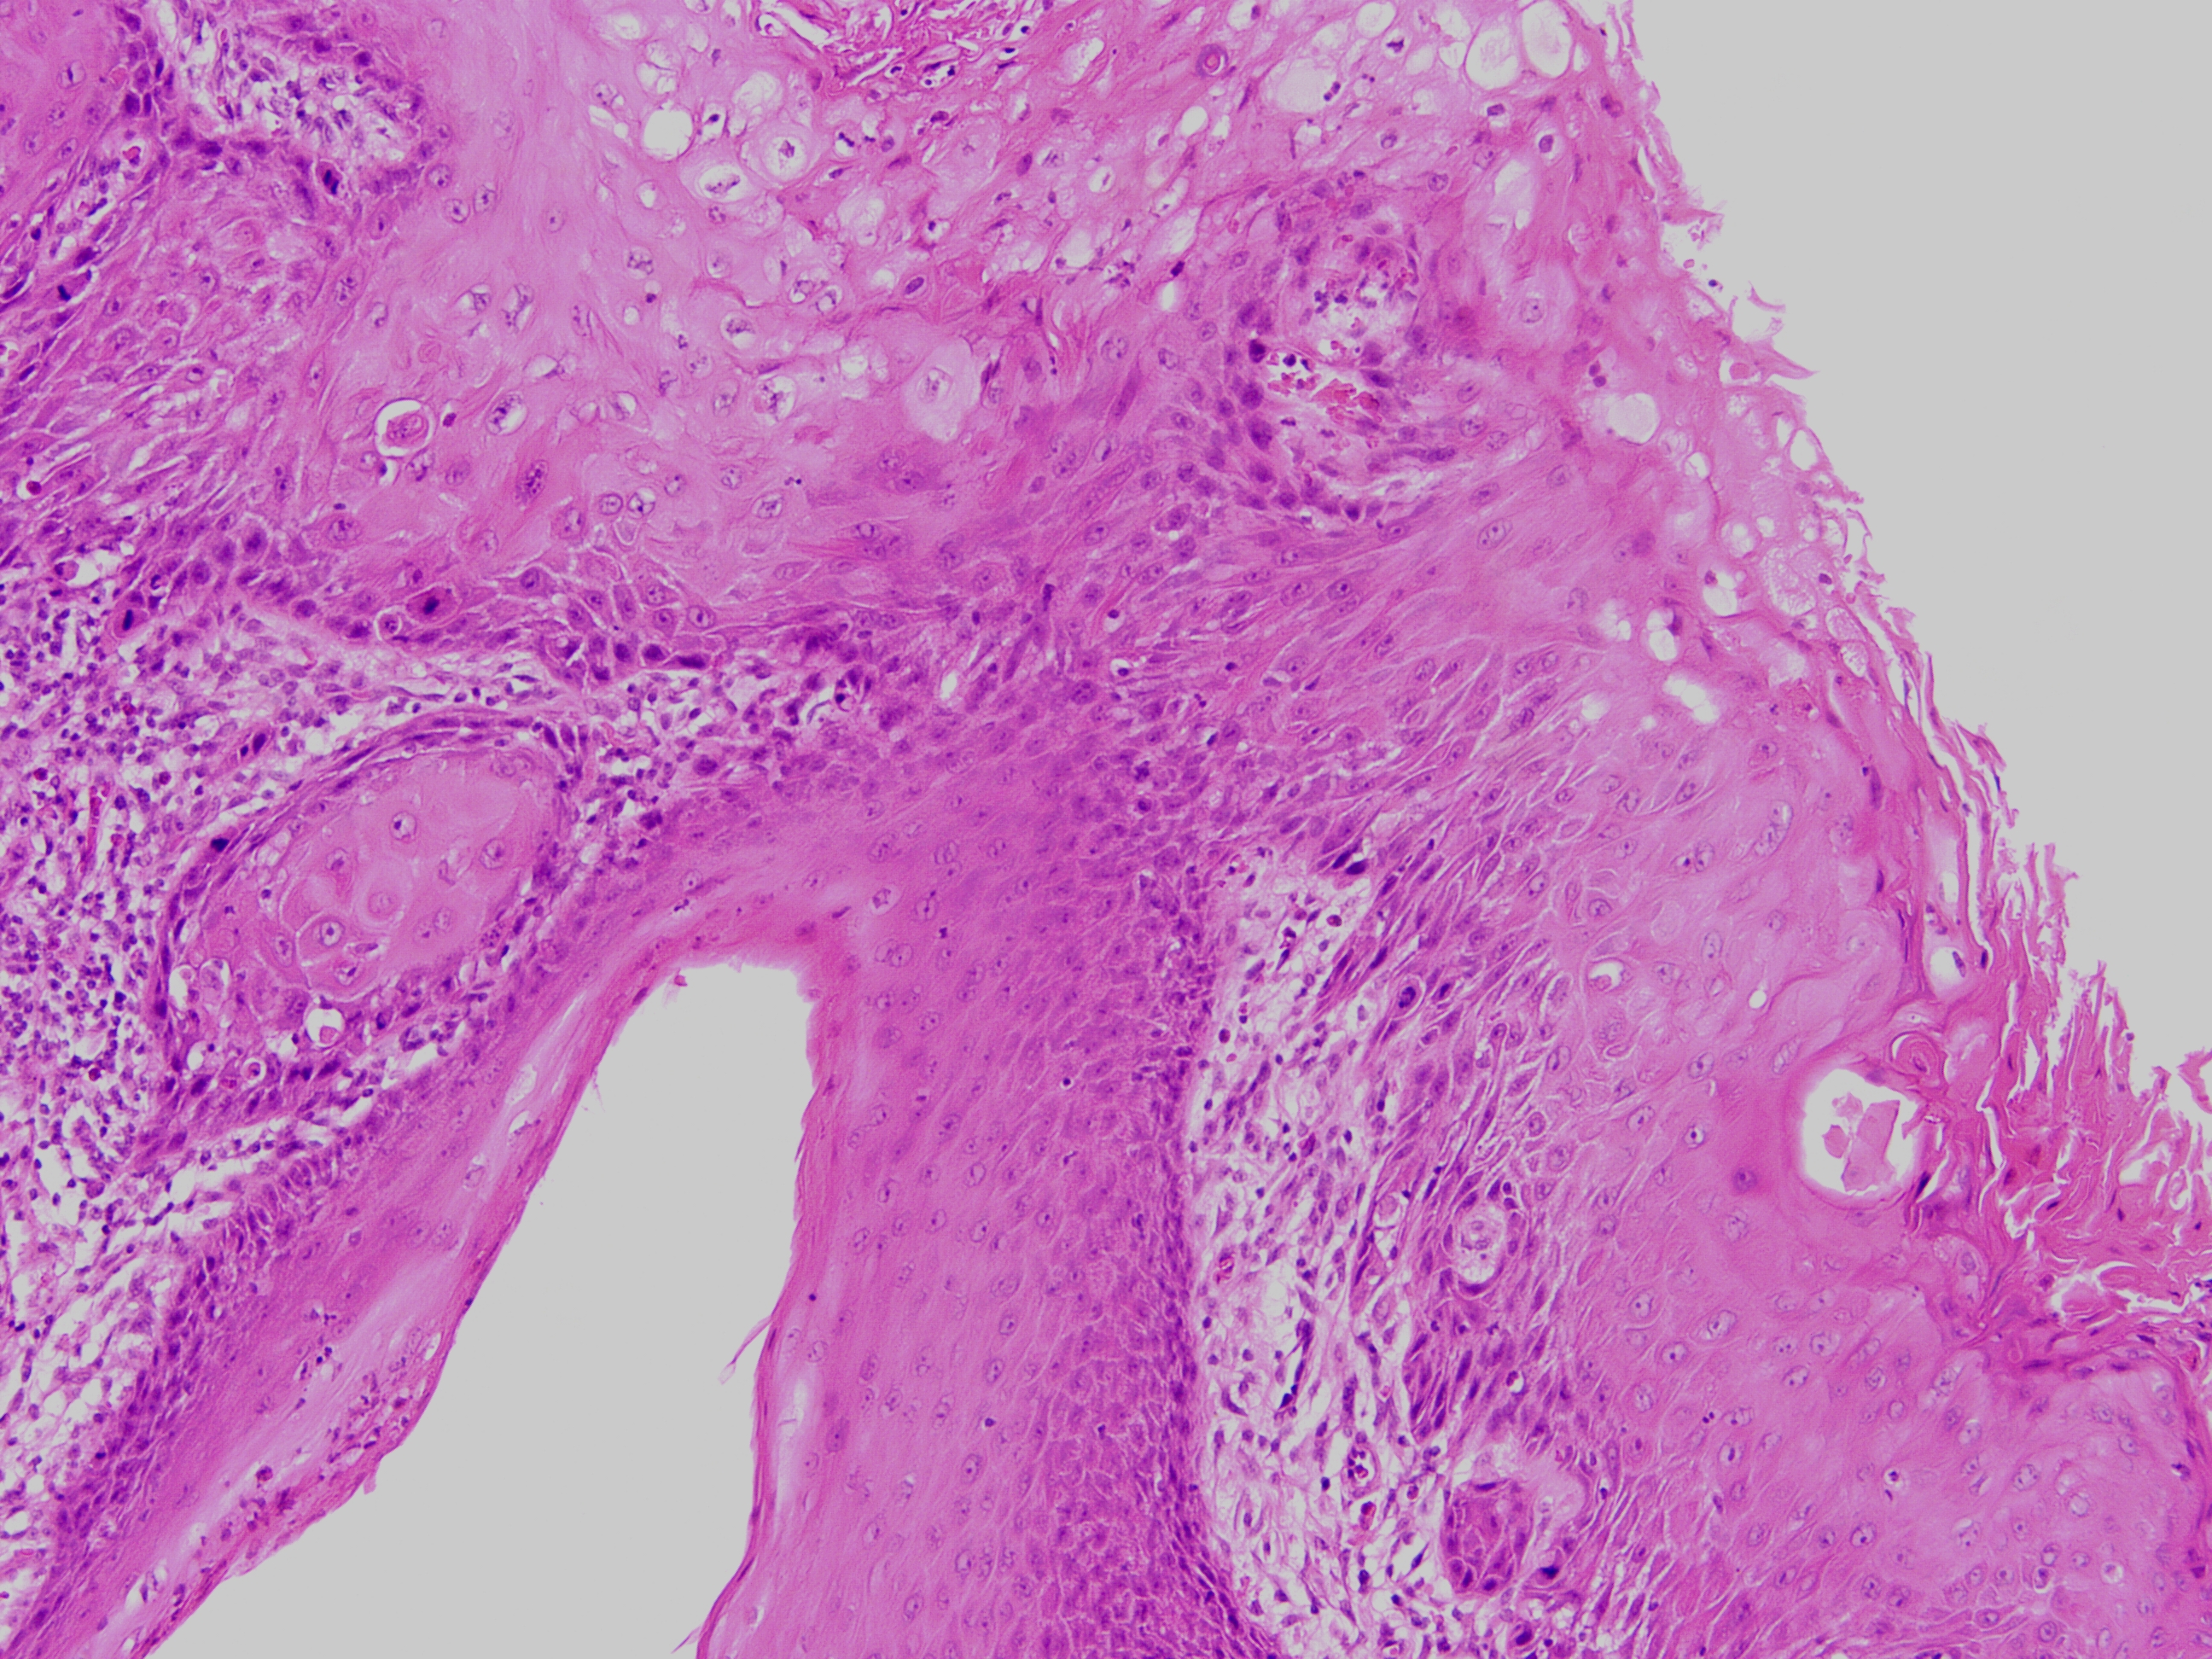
(H&E, total magnification 100×)
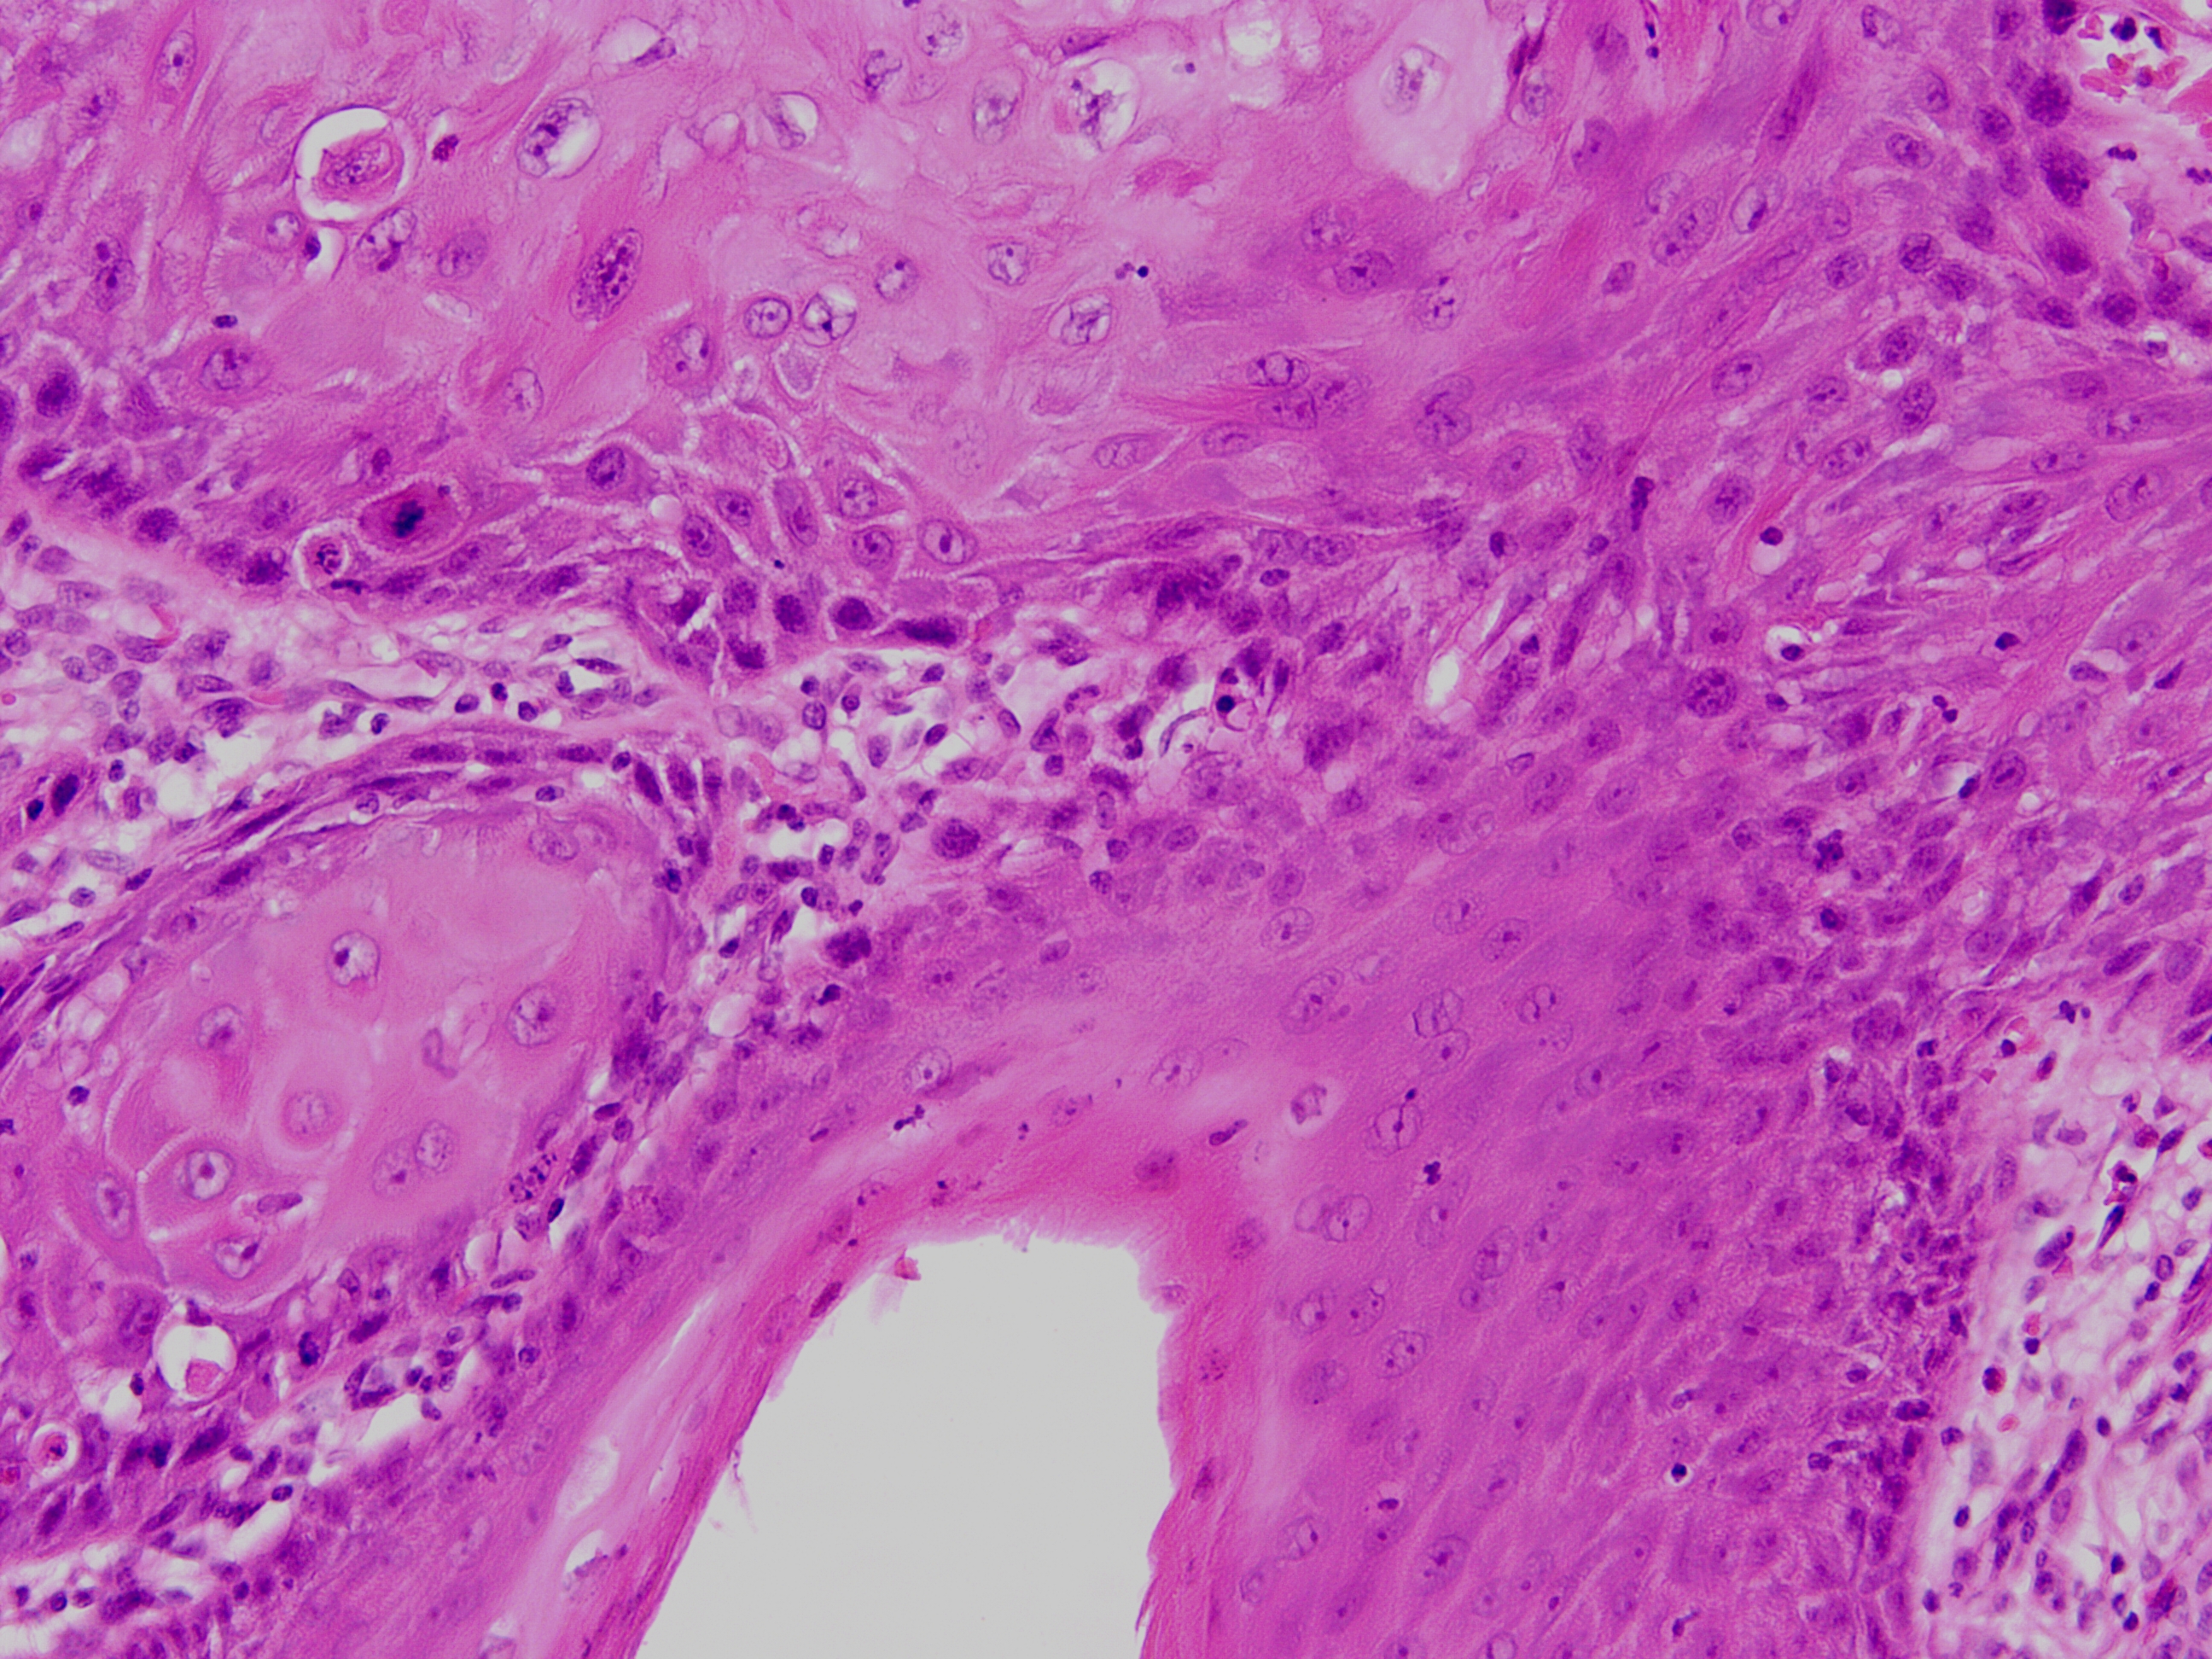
(H&E, total magnification 200×)
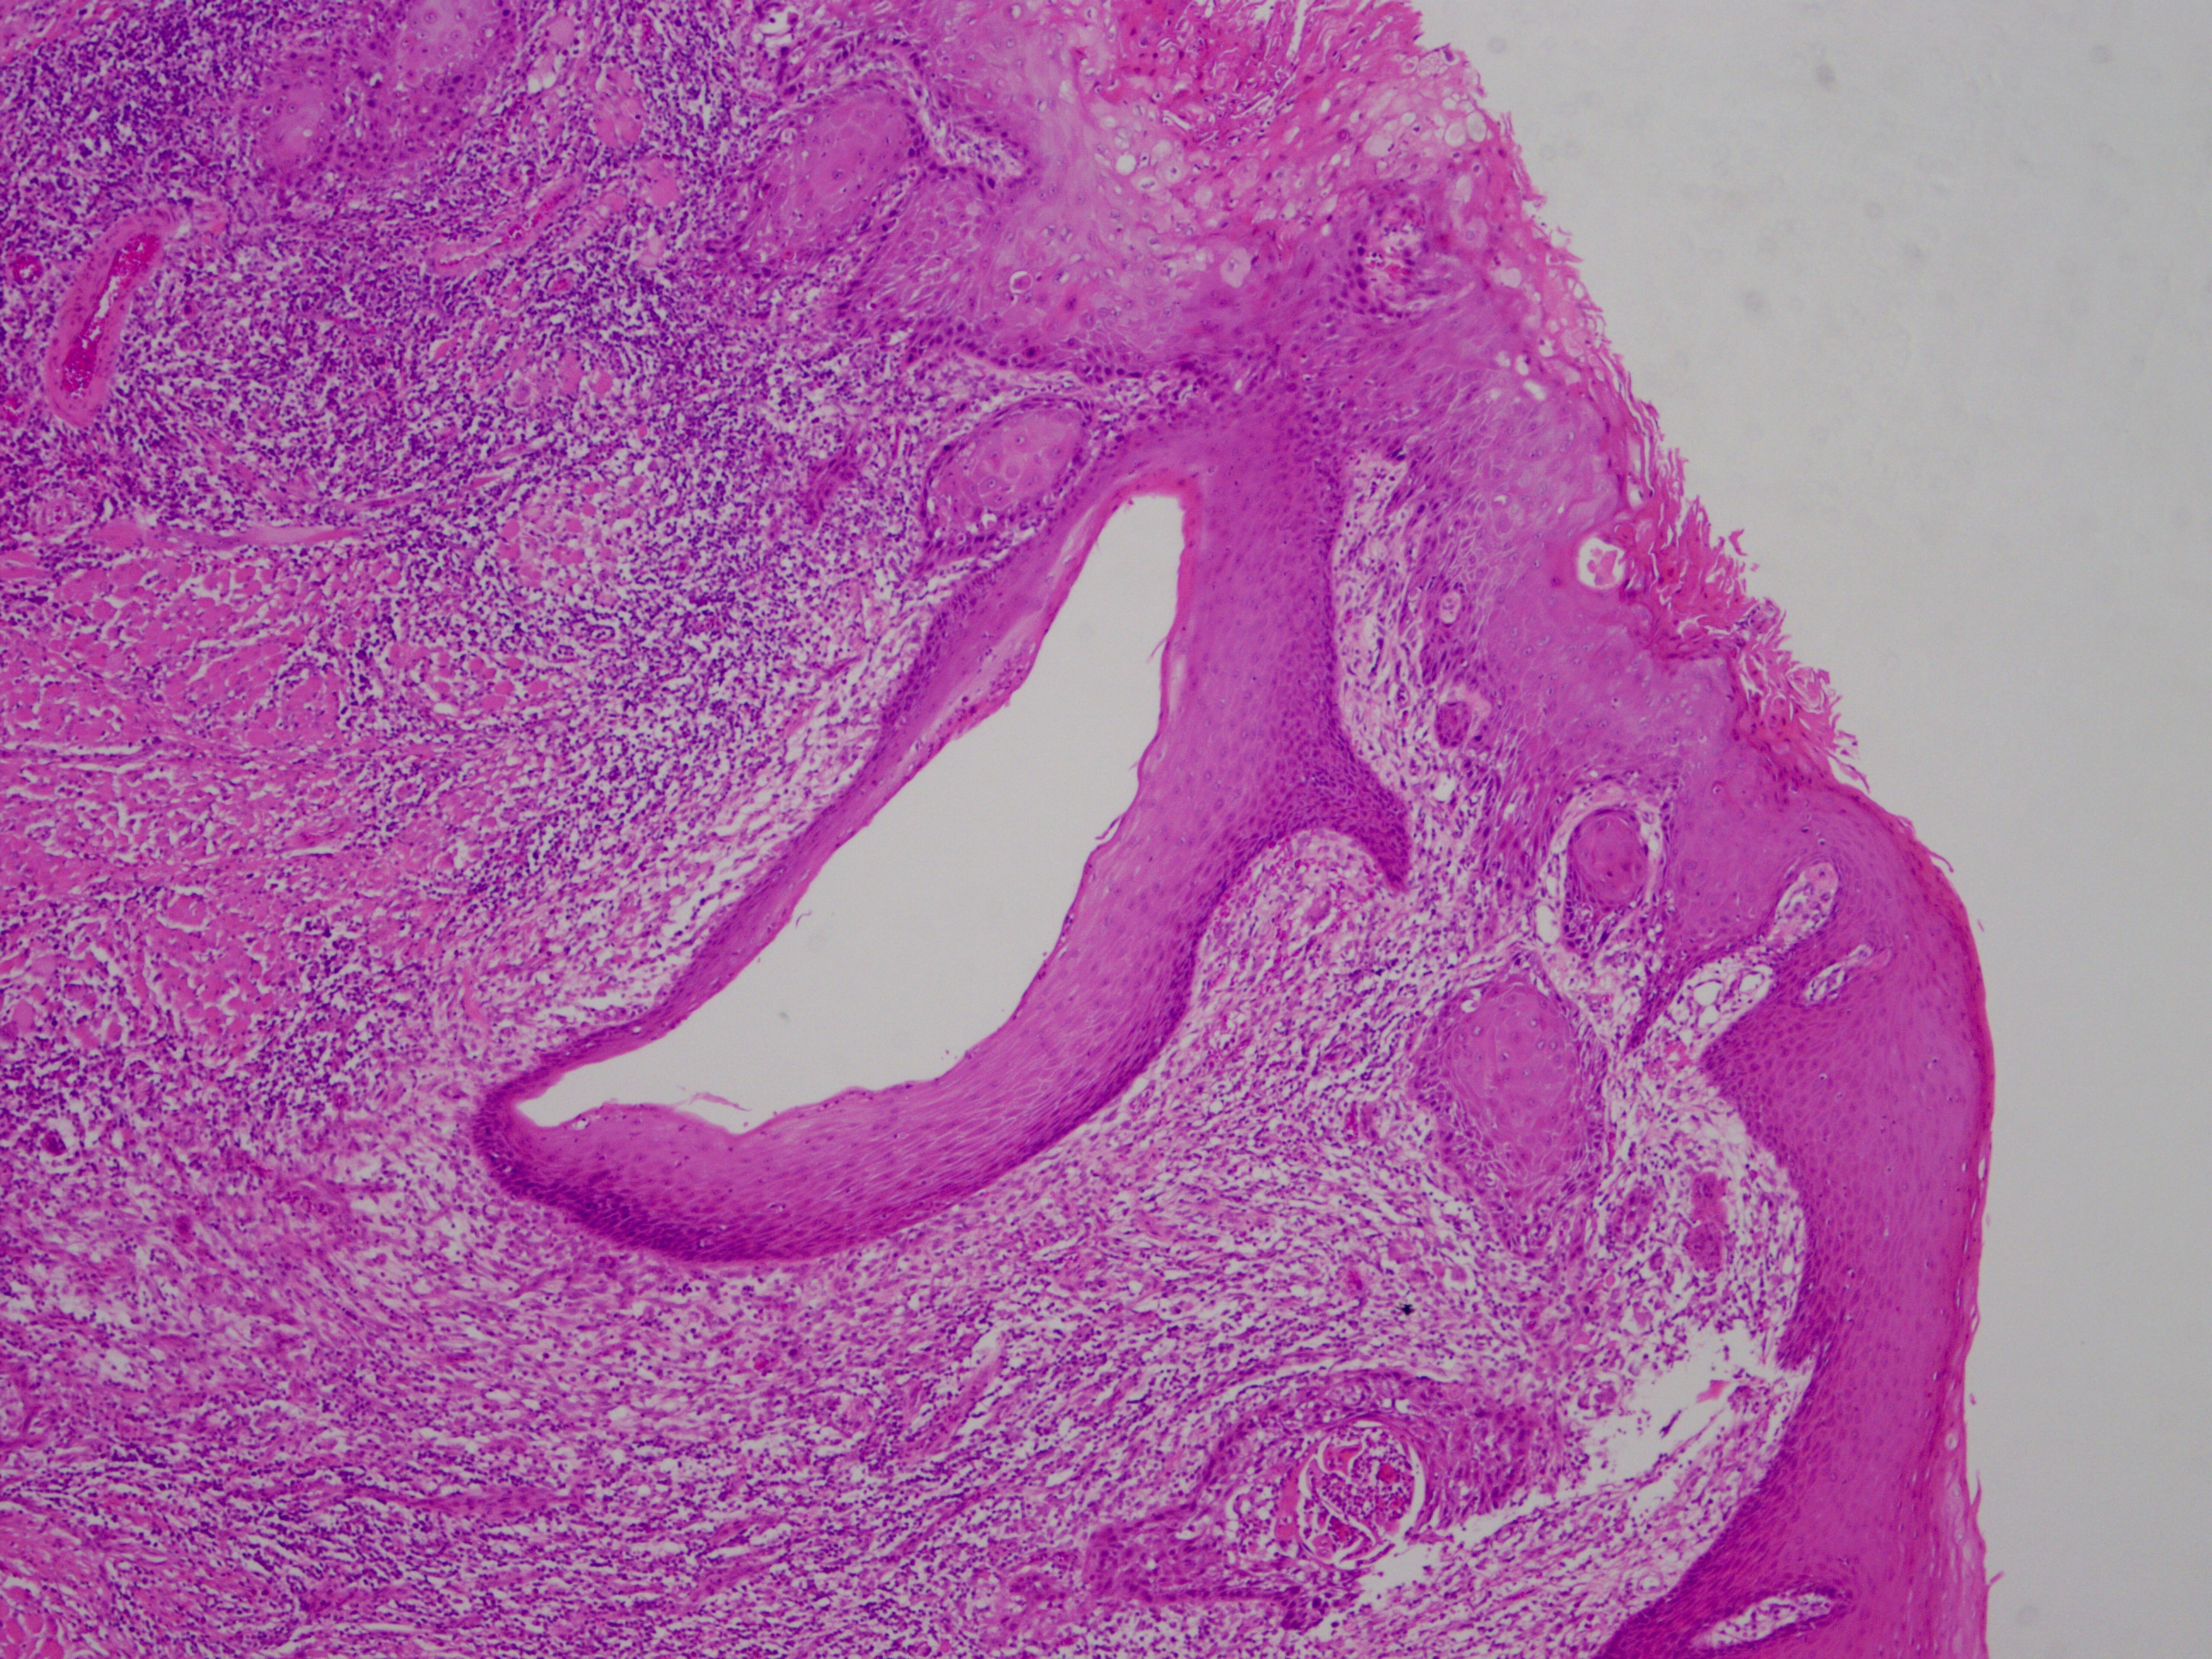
(H&E, total magnification 40×)
H&E-stained tissue from a patient who had surgery for a lesion of the tongue. The photos show the tumor.
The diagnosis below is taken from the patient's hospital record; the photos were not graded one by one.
The patient's tumor was reported as well differentiated oral squamous cell carcinoma.